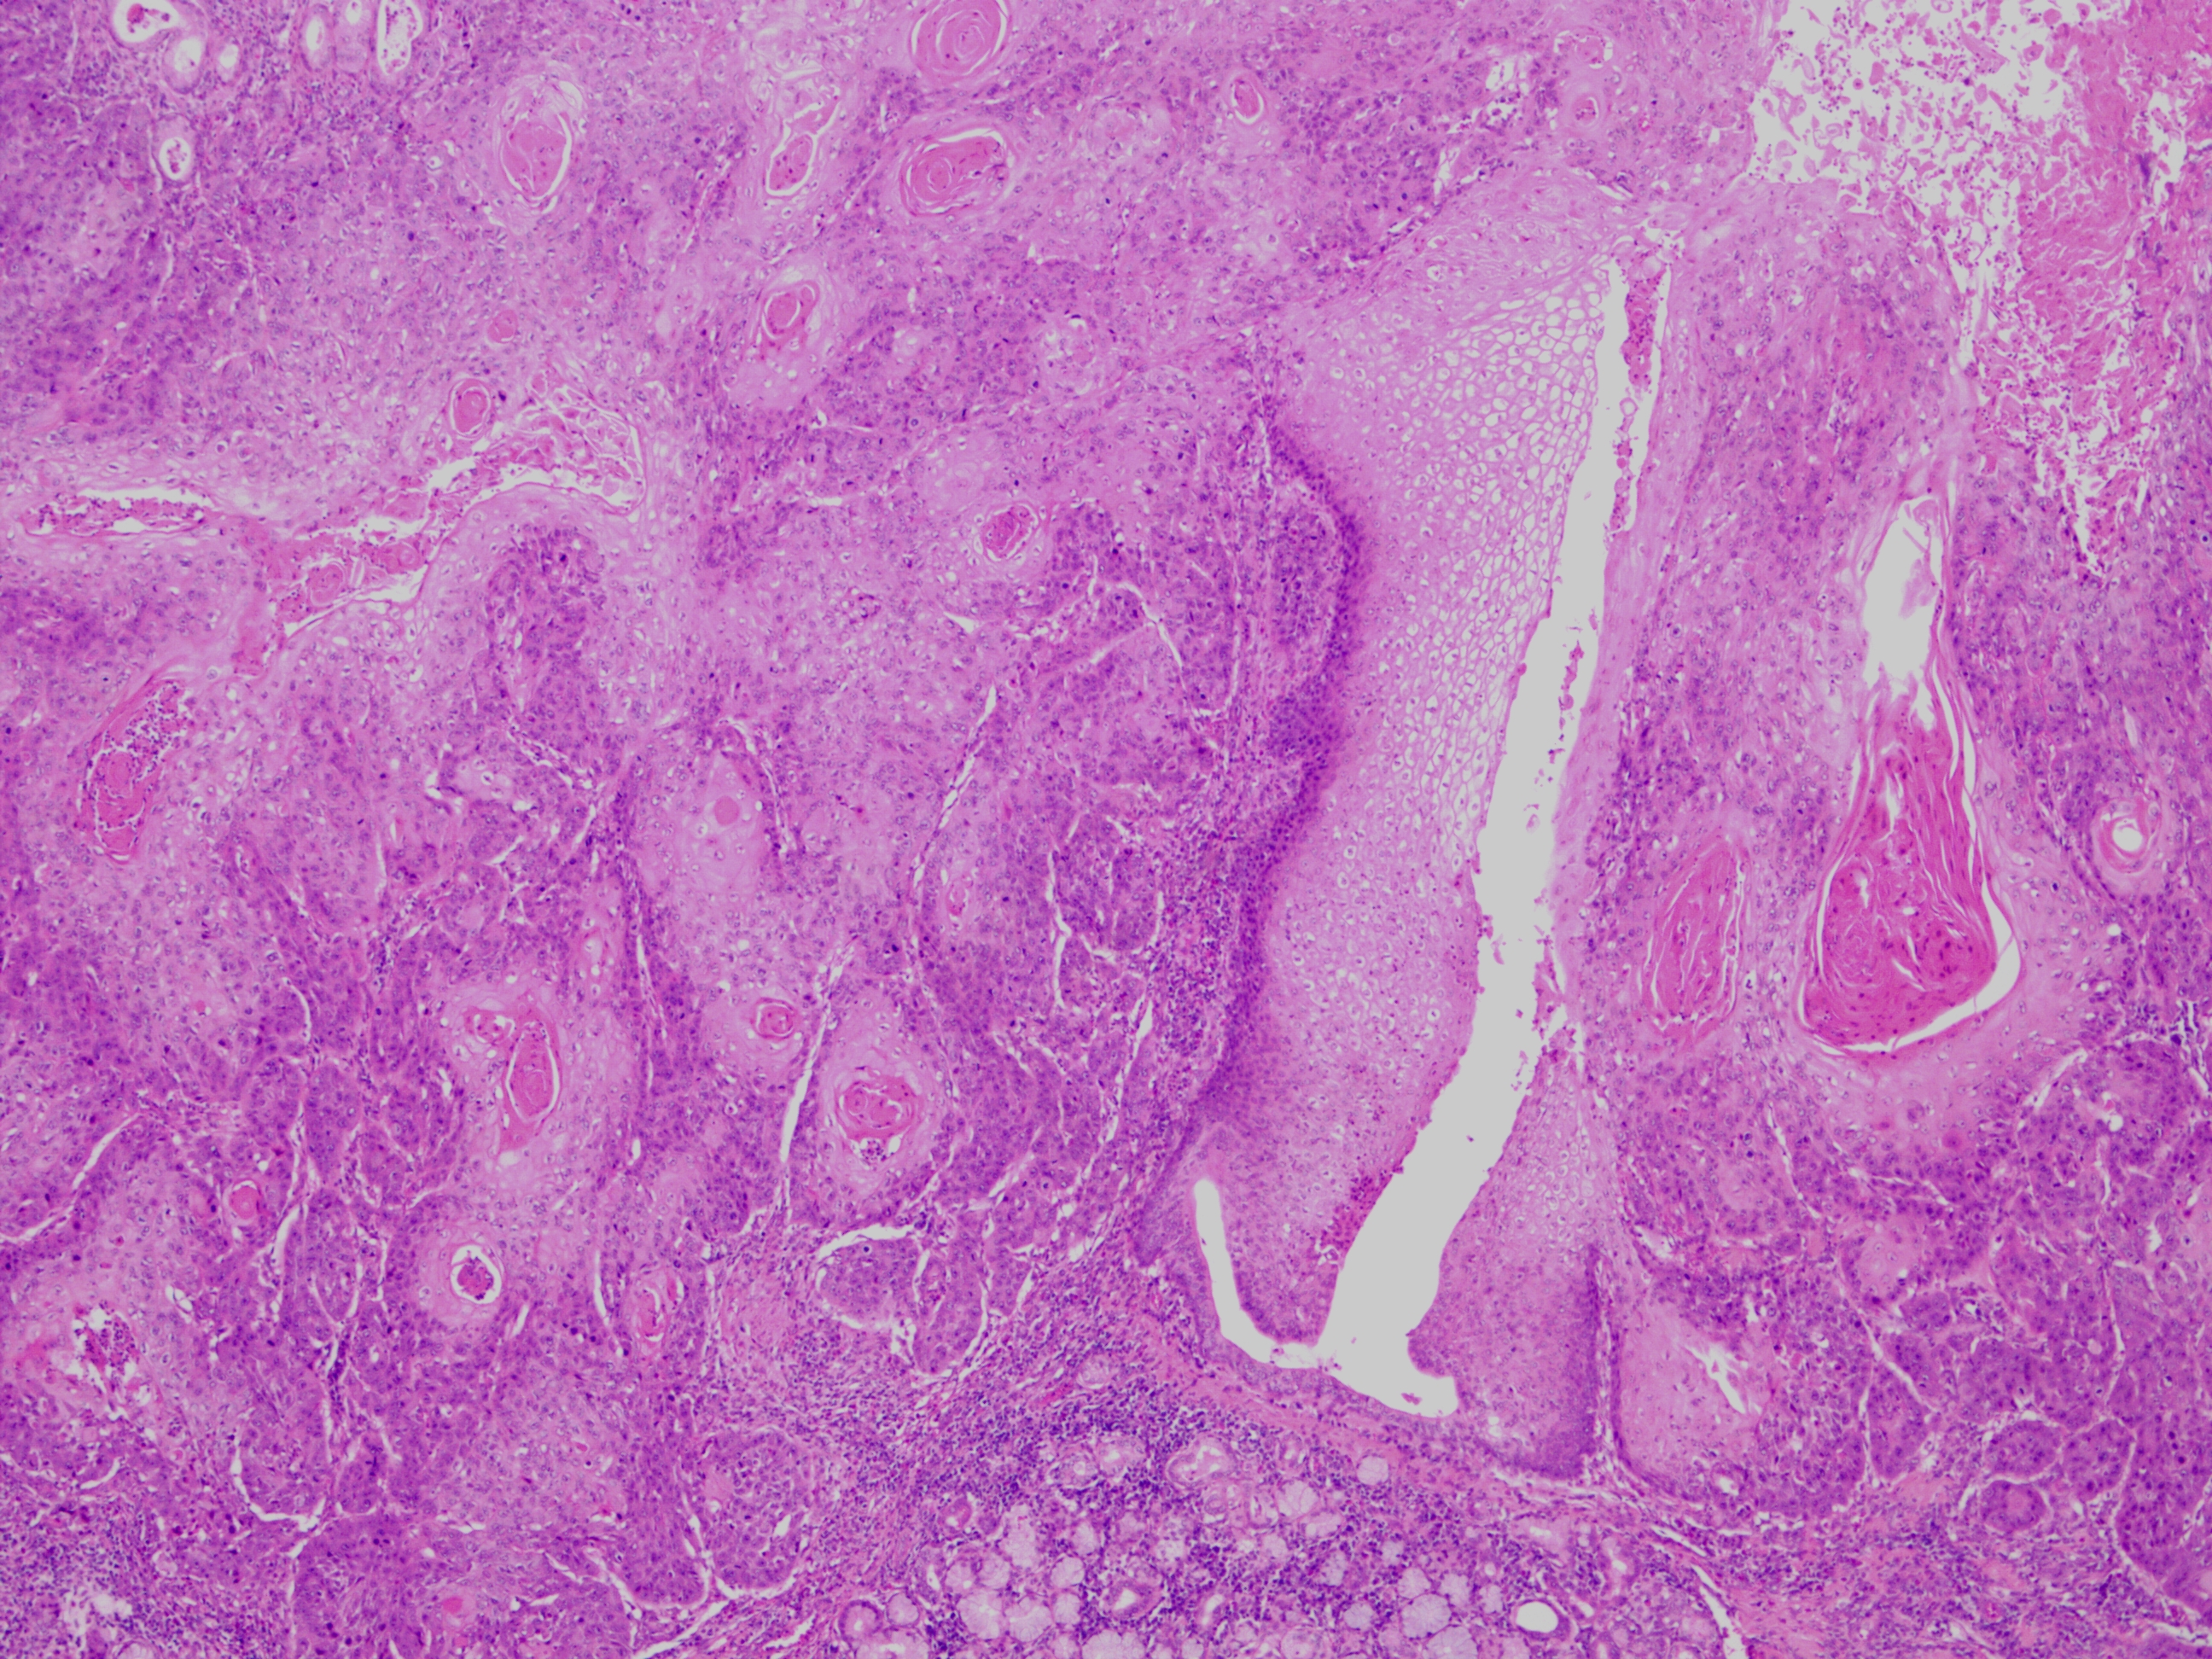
View 1: 4x objective.
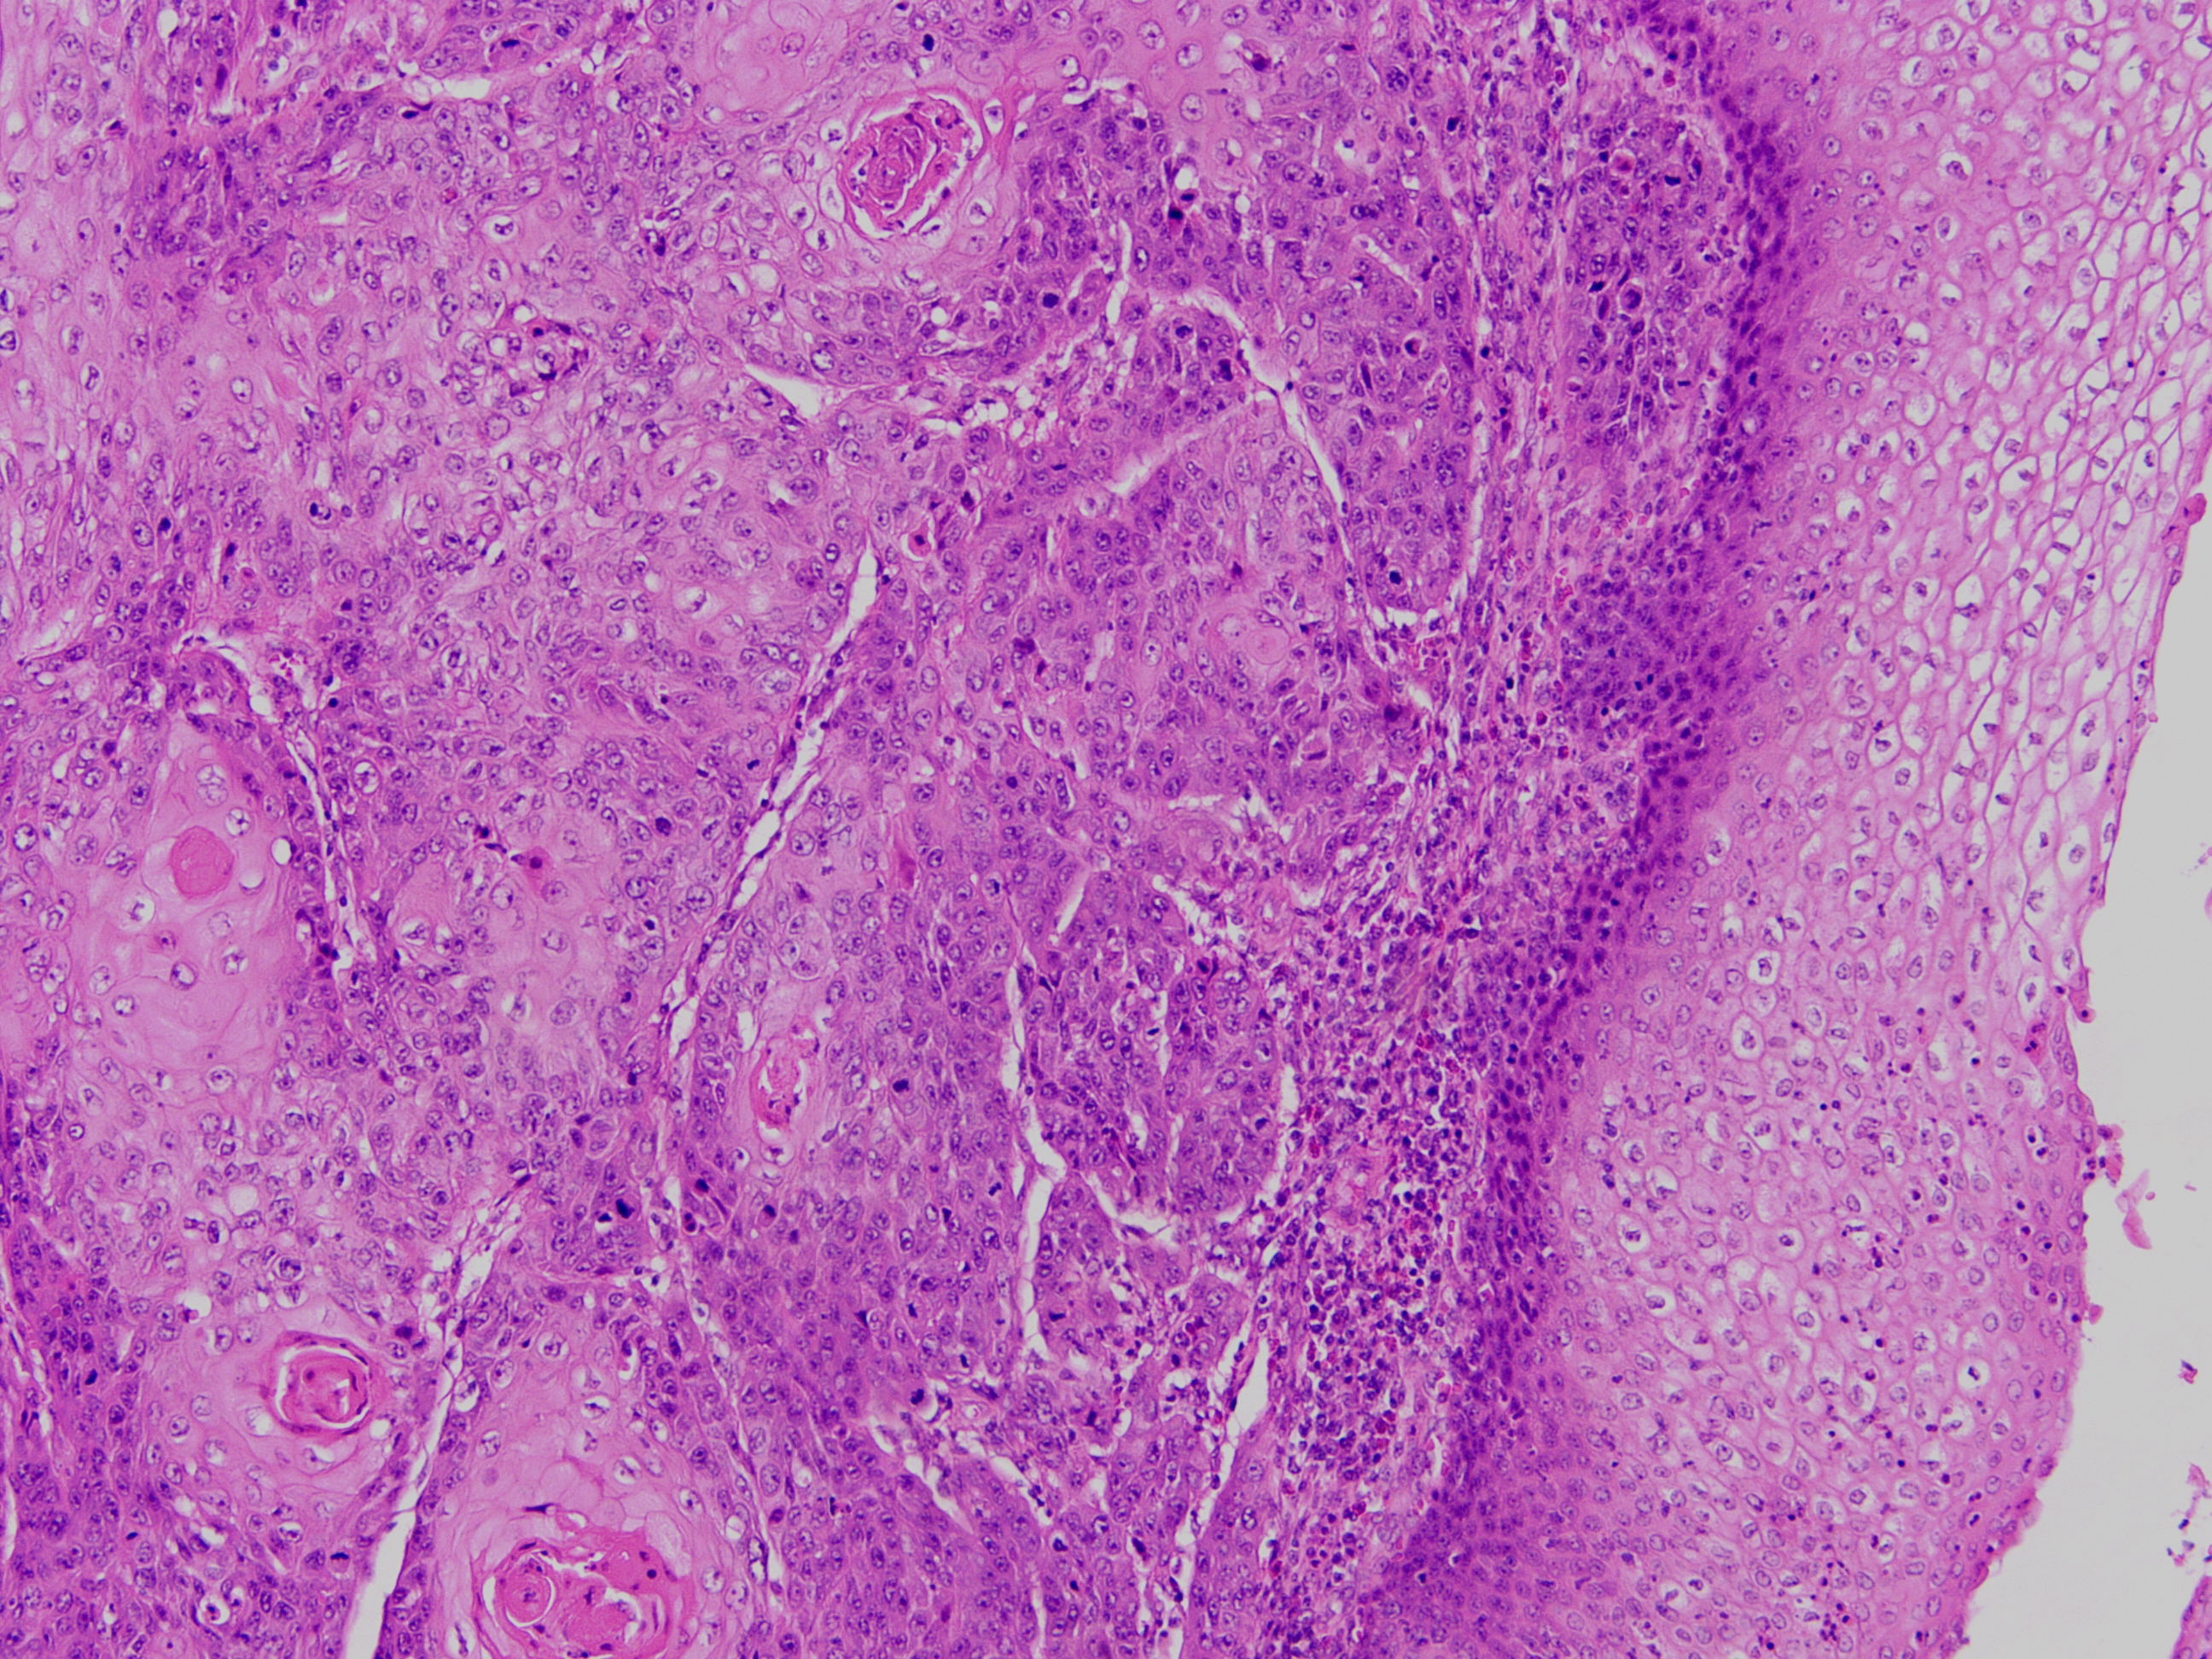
View 2: 10x objective.
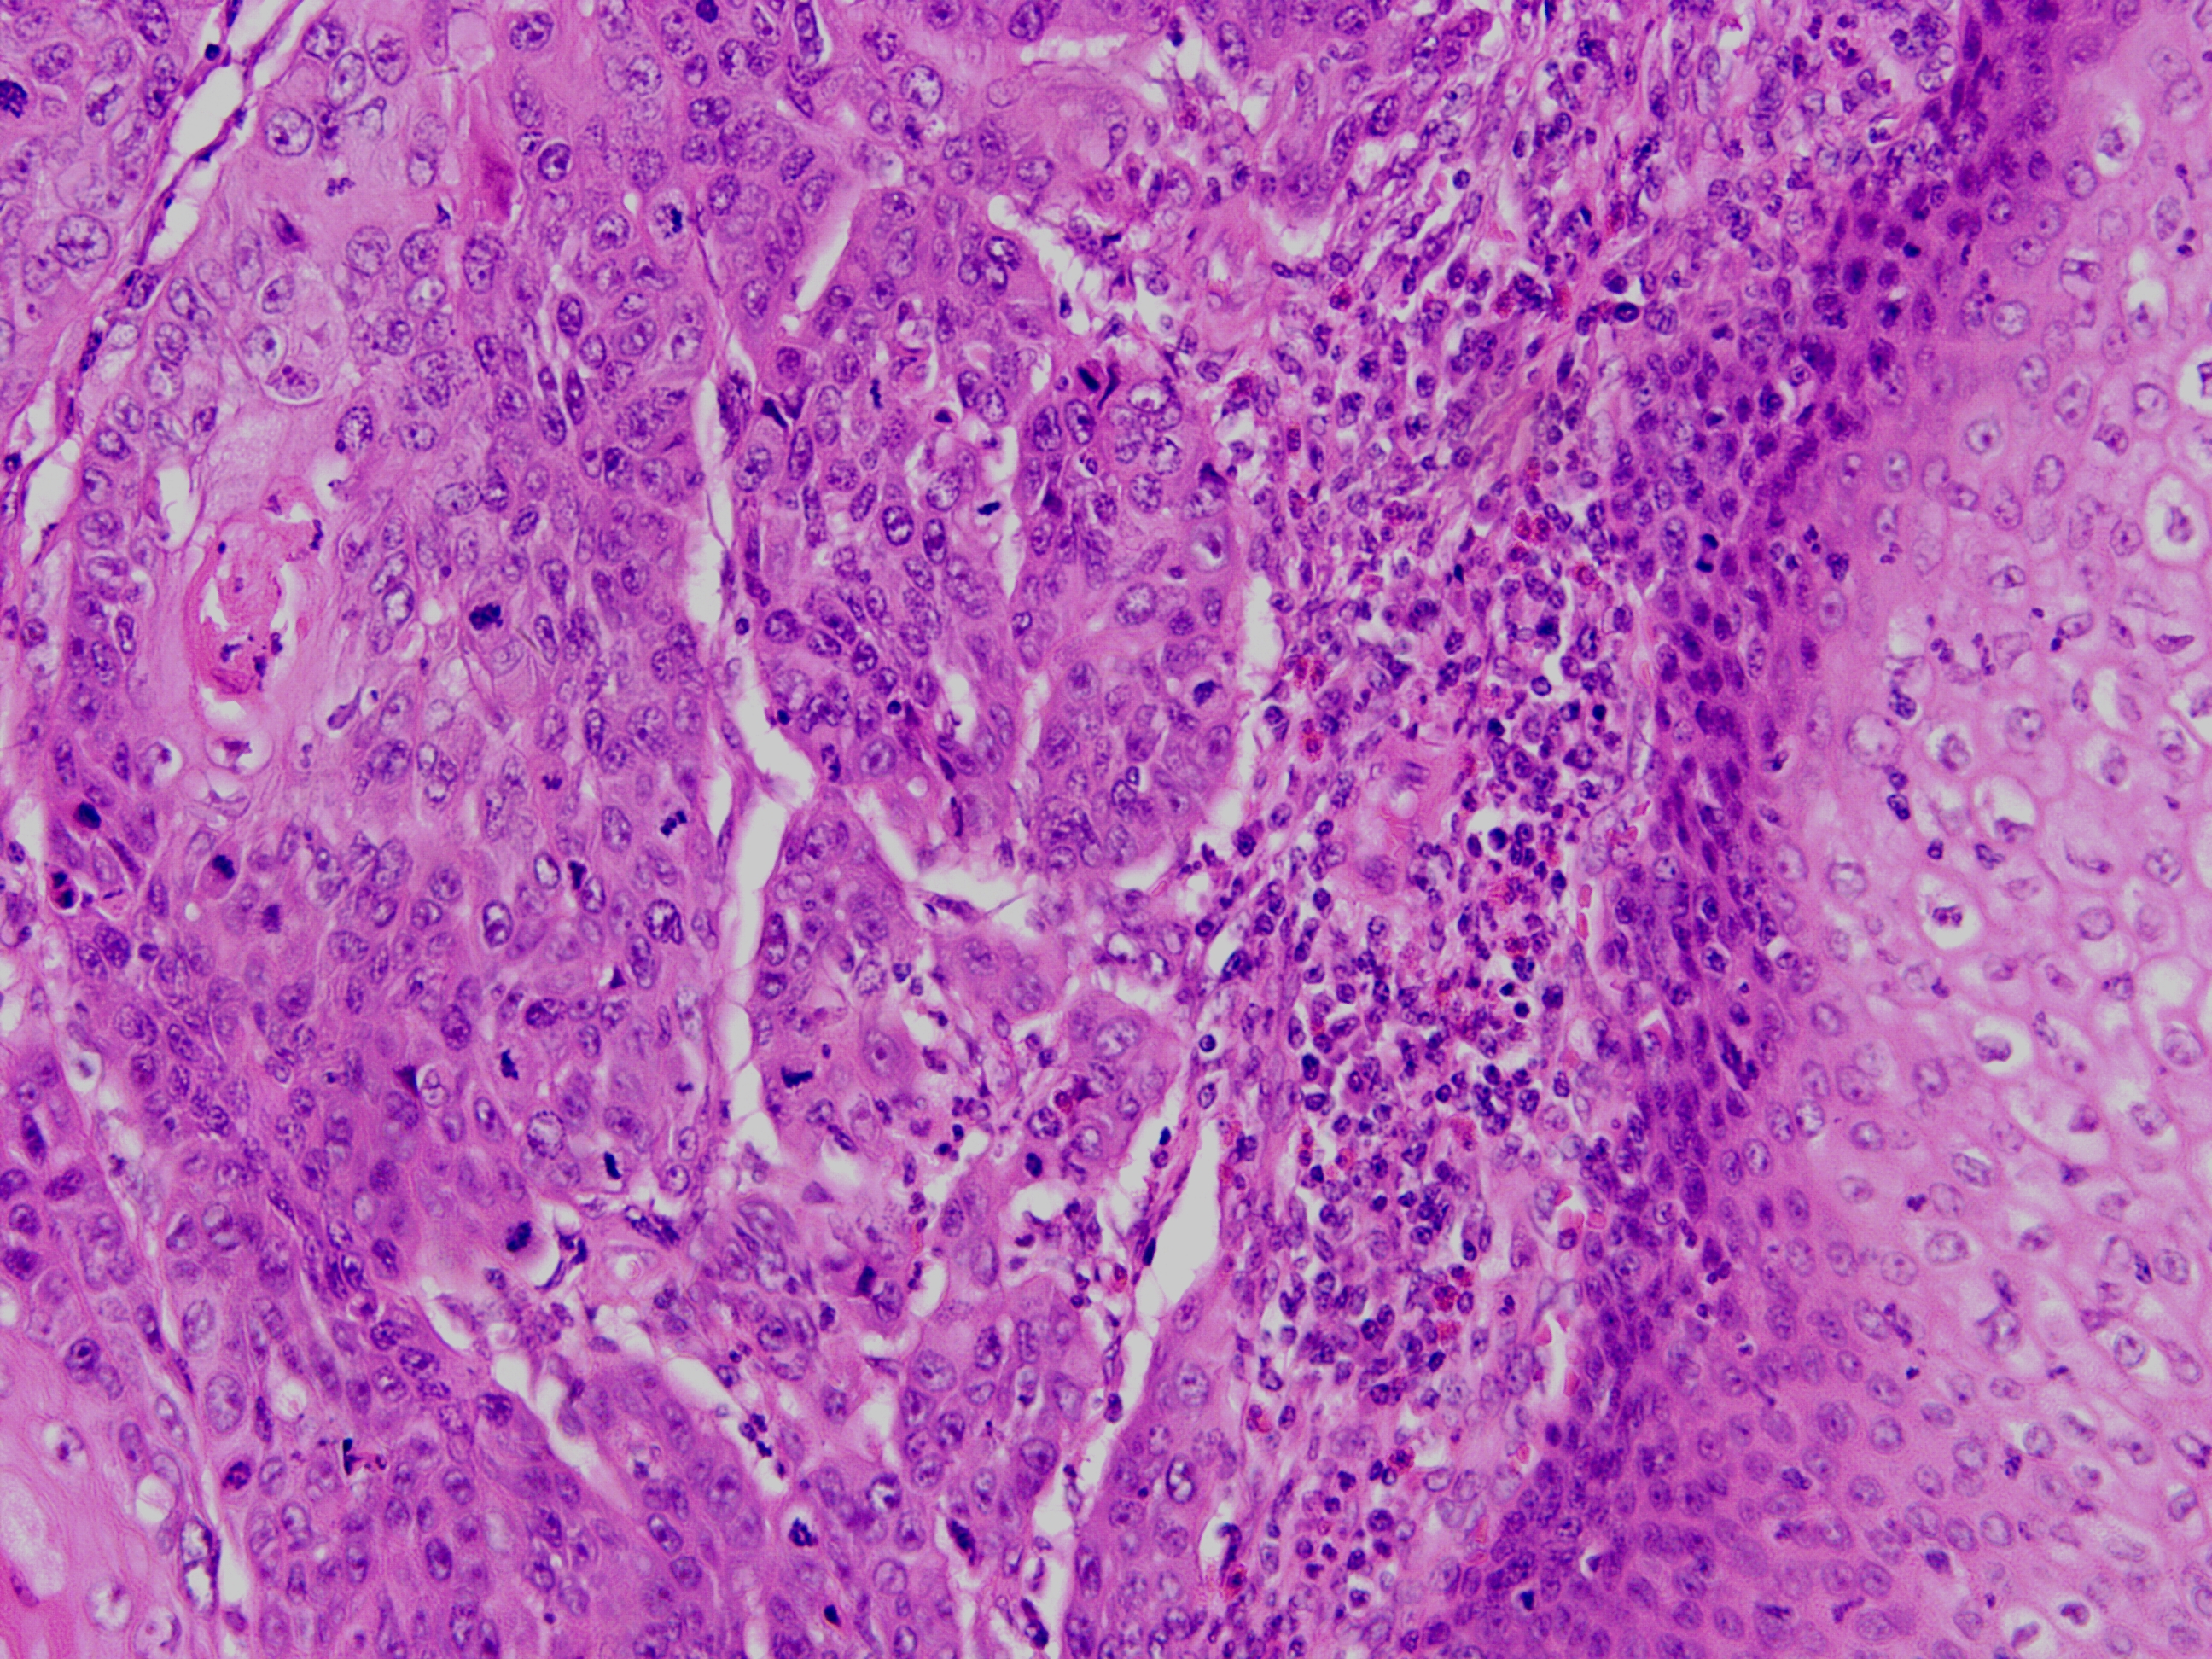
View 3: 20x objective.
Paraffin section from the oropharynx or palate, H&E: three microscope photos from the central part of the tumor.
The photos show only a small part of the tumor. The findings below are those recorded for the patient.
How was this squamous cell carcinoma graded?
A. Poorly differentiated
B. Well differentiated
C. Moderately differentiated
Moderately differentiated (option C).
The record notes metastasis to head and neck lymph nodes. No evidence of perineural invasion or vascular invasion is recorded. The surgical margin was clear of tumor.